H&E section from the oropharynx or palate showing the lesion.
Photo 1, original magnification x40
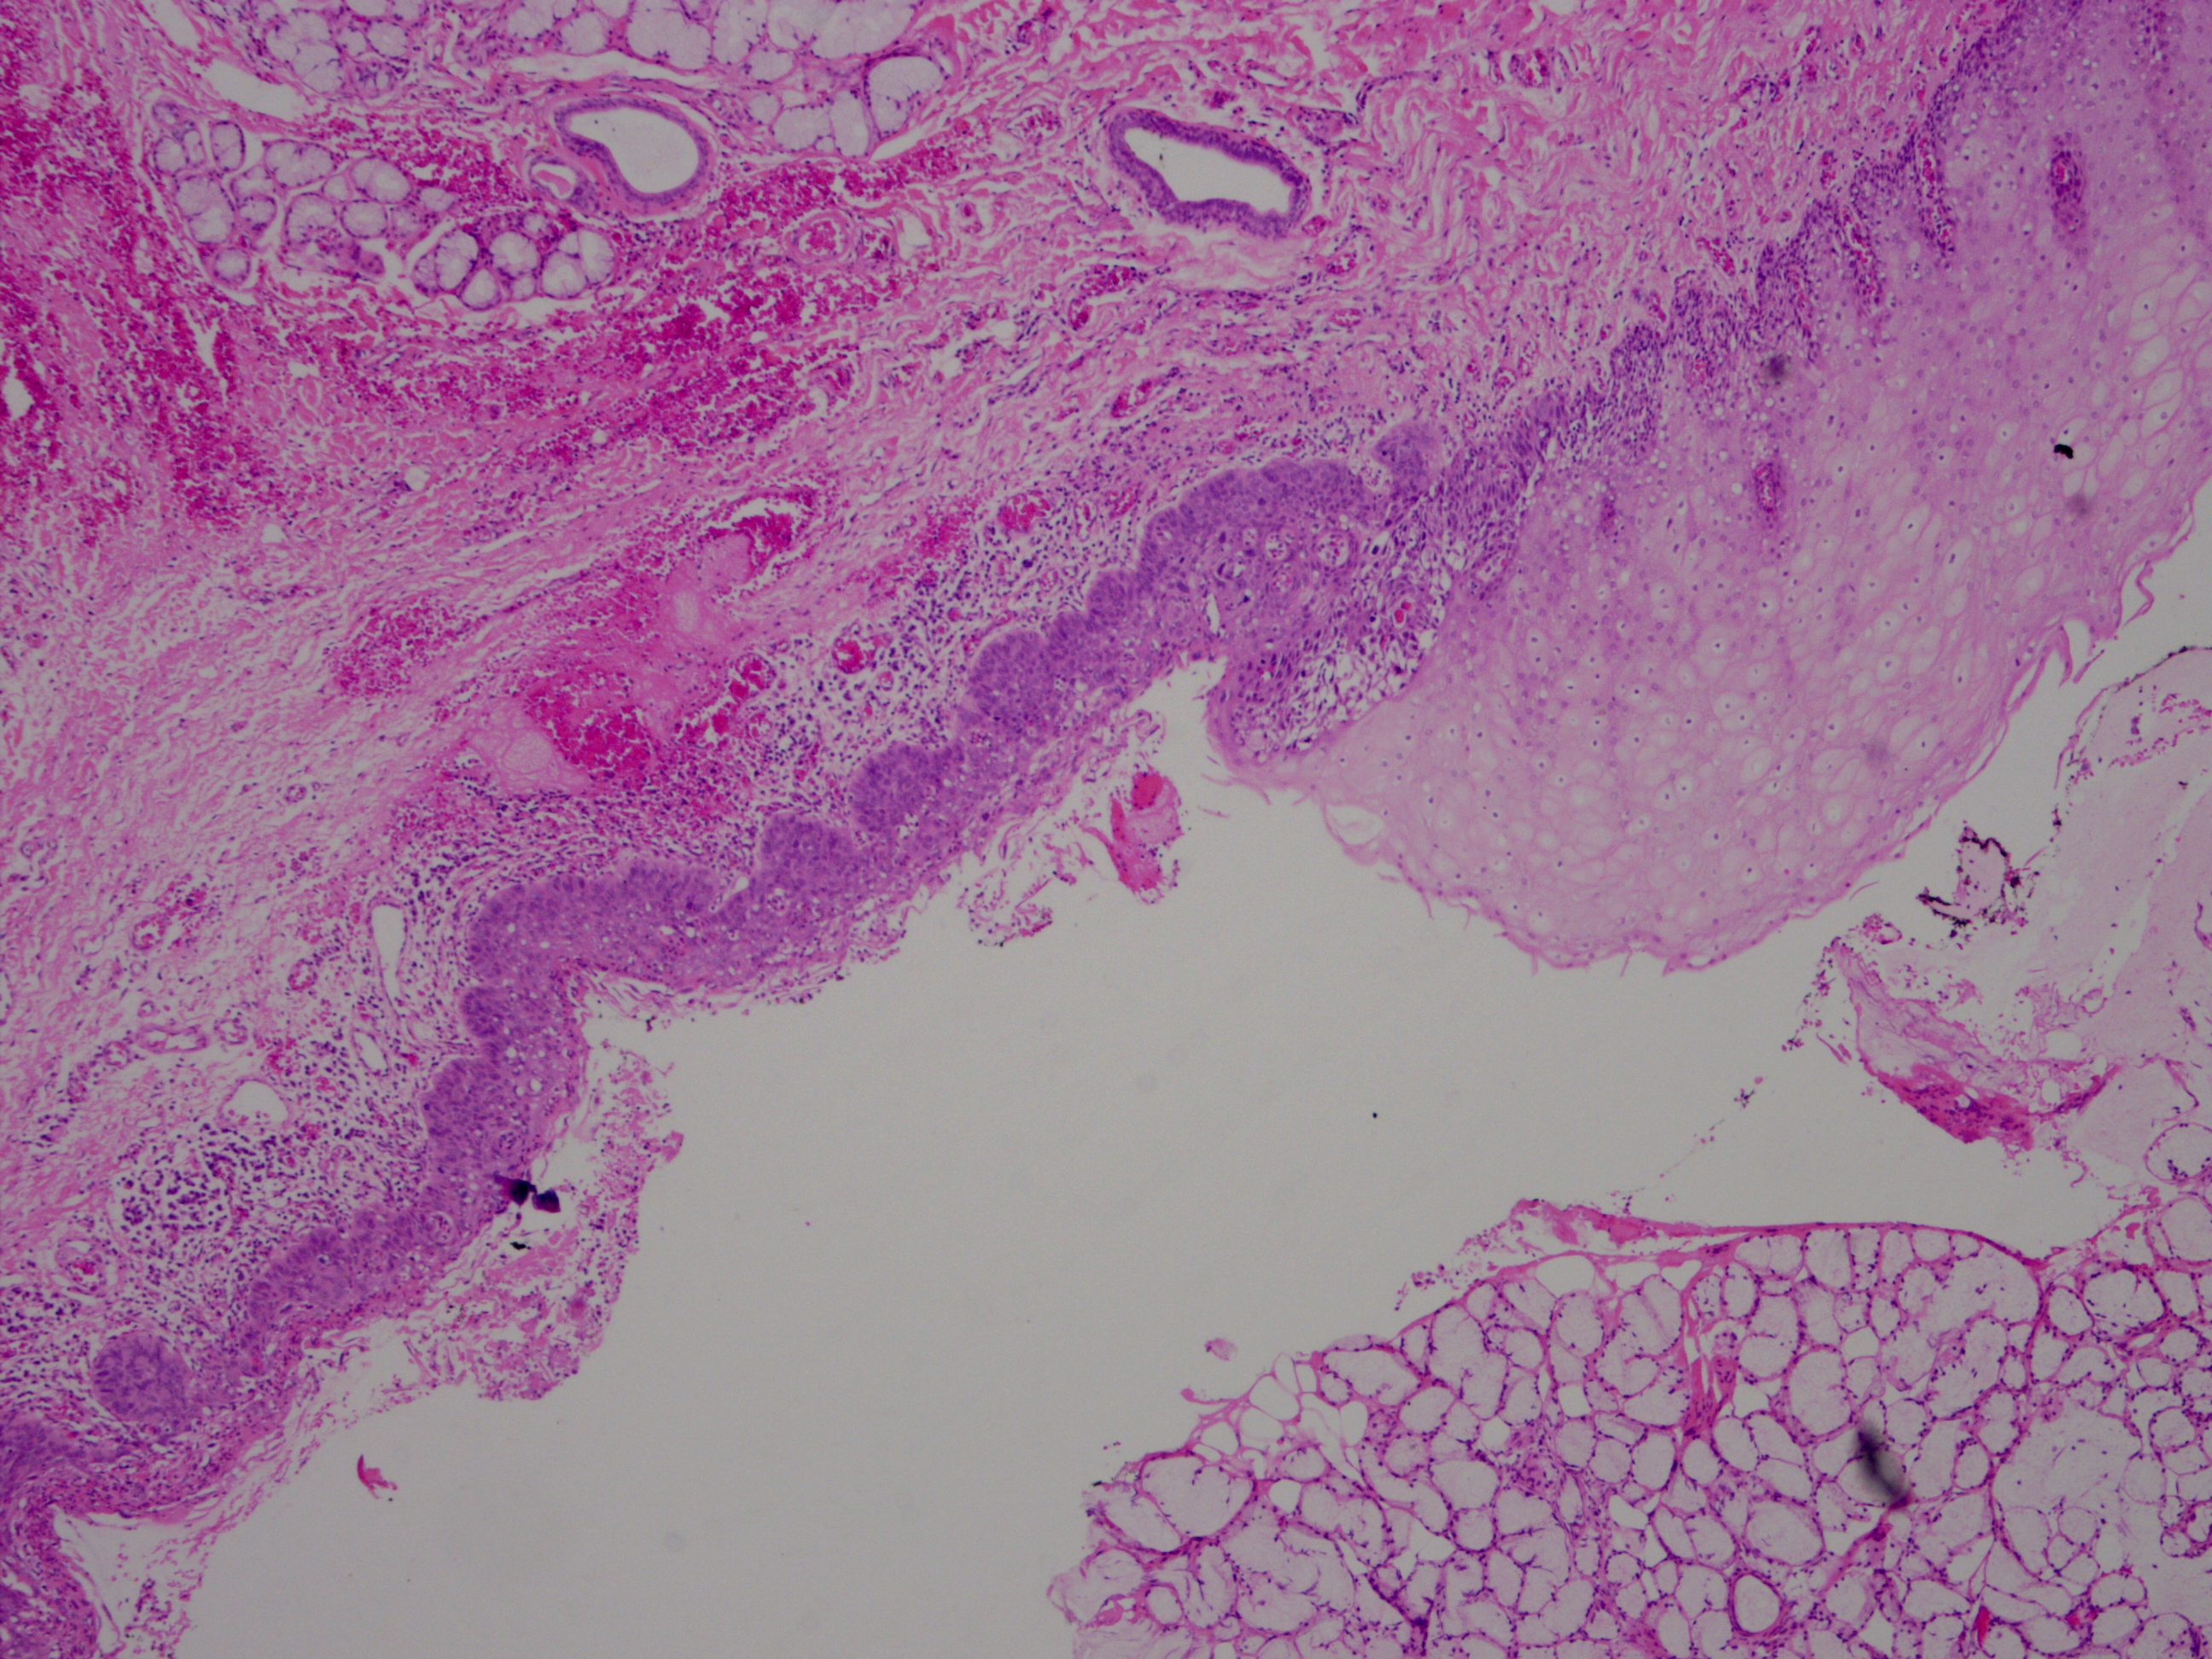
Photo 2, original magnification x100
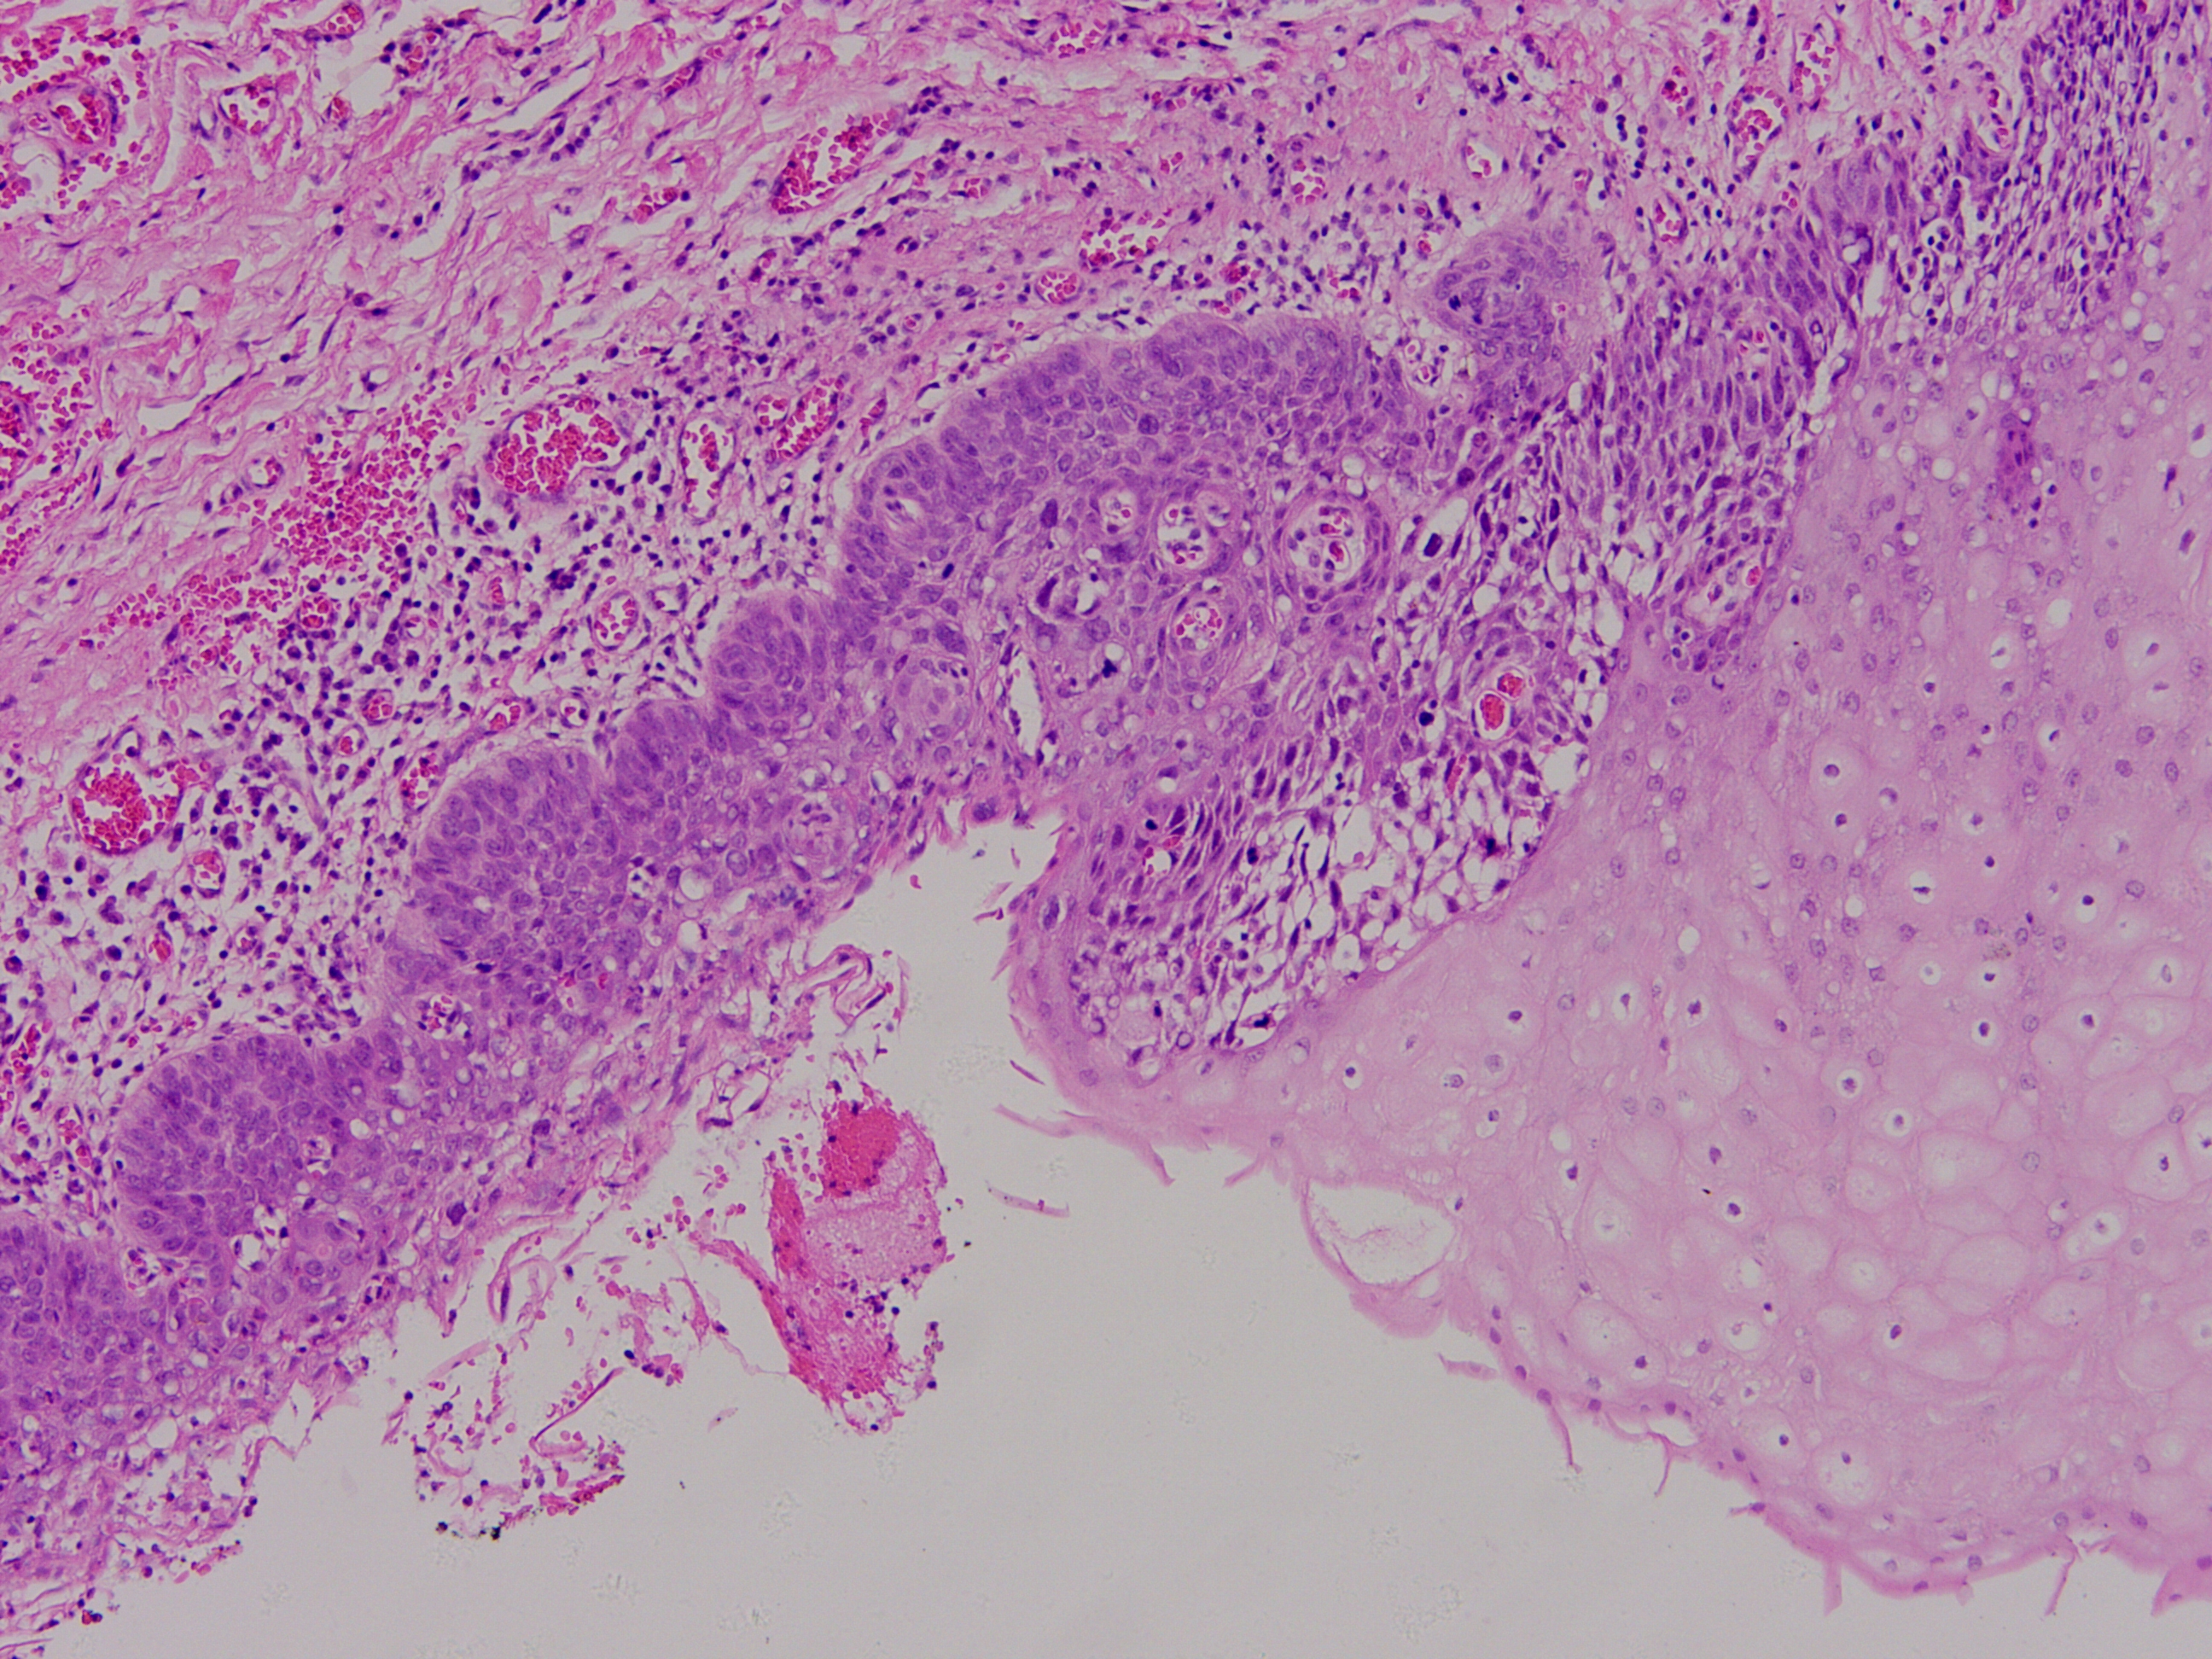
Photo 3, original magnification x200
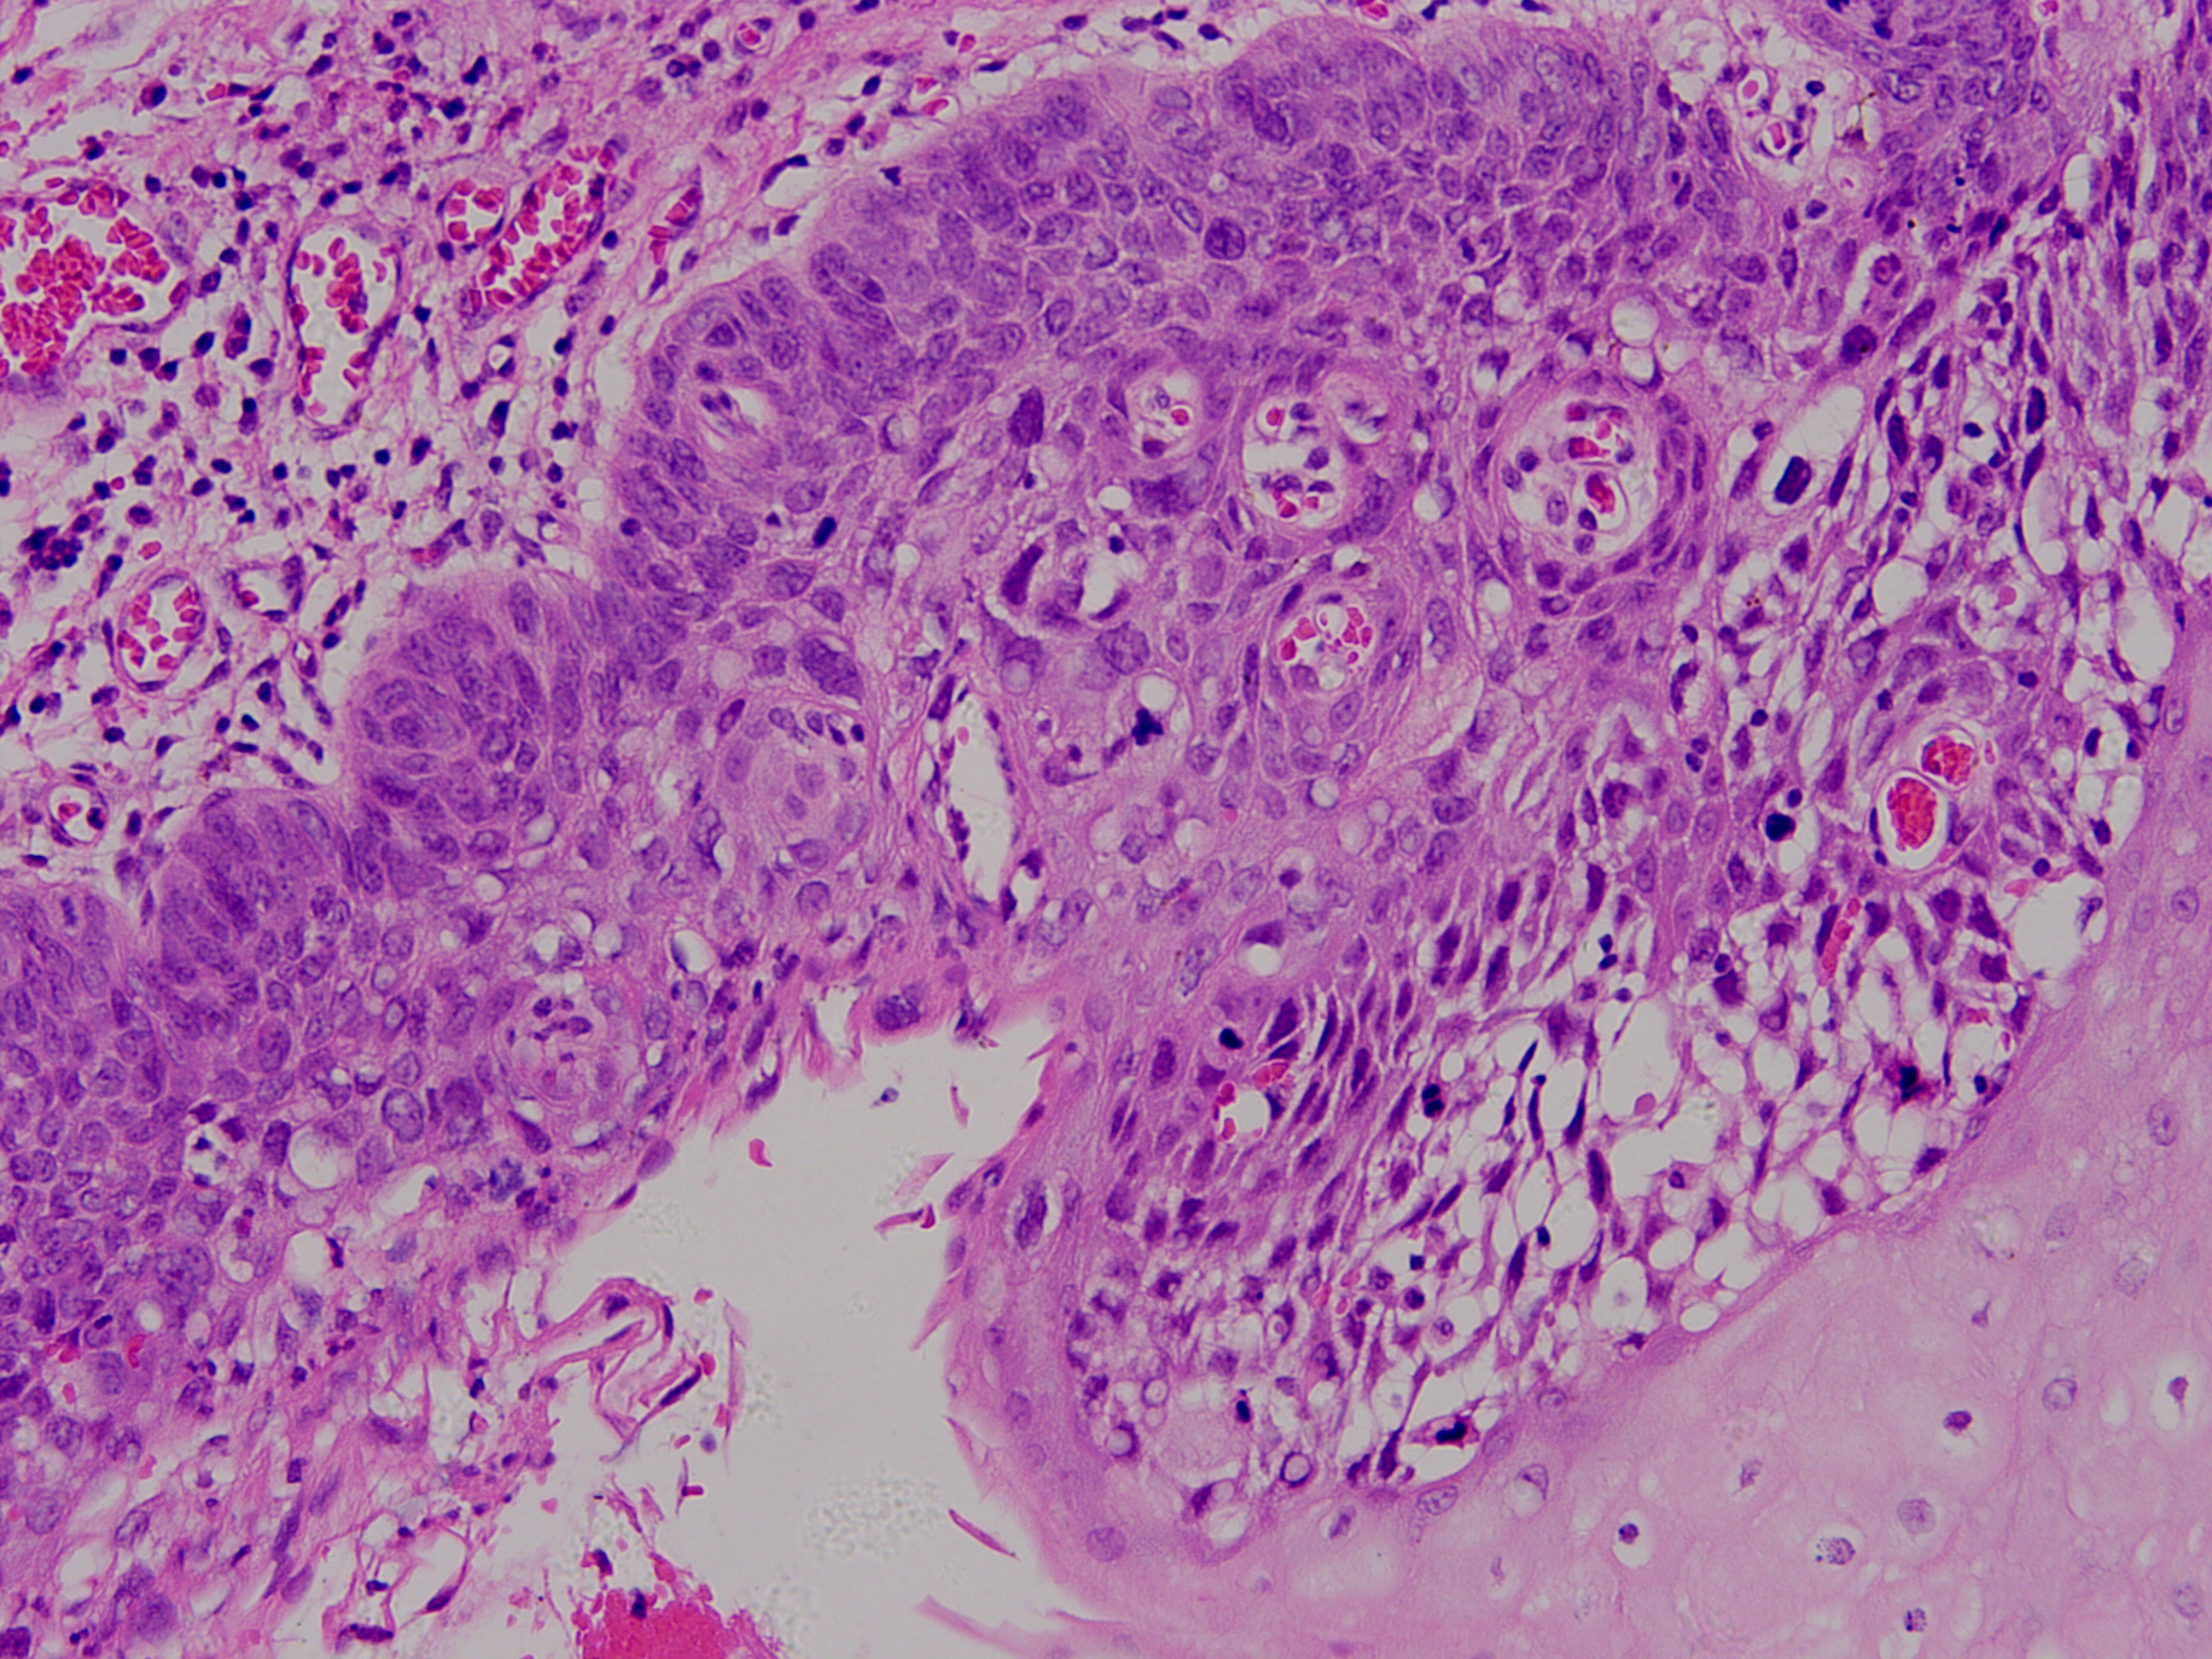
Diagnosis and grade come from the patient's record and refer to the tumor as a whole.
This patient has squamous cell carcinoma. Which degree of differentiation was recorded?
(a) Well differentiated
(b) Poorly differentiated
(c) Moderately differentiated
Moderately differentiated (option c).